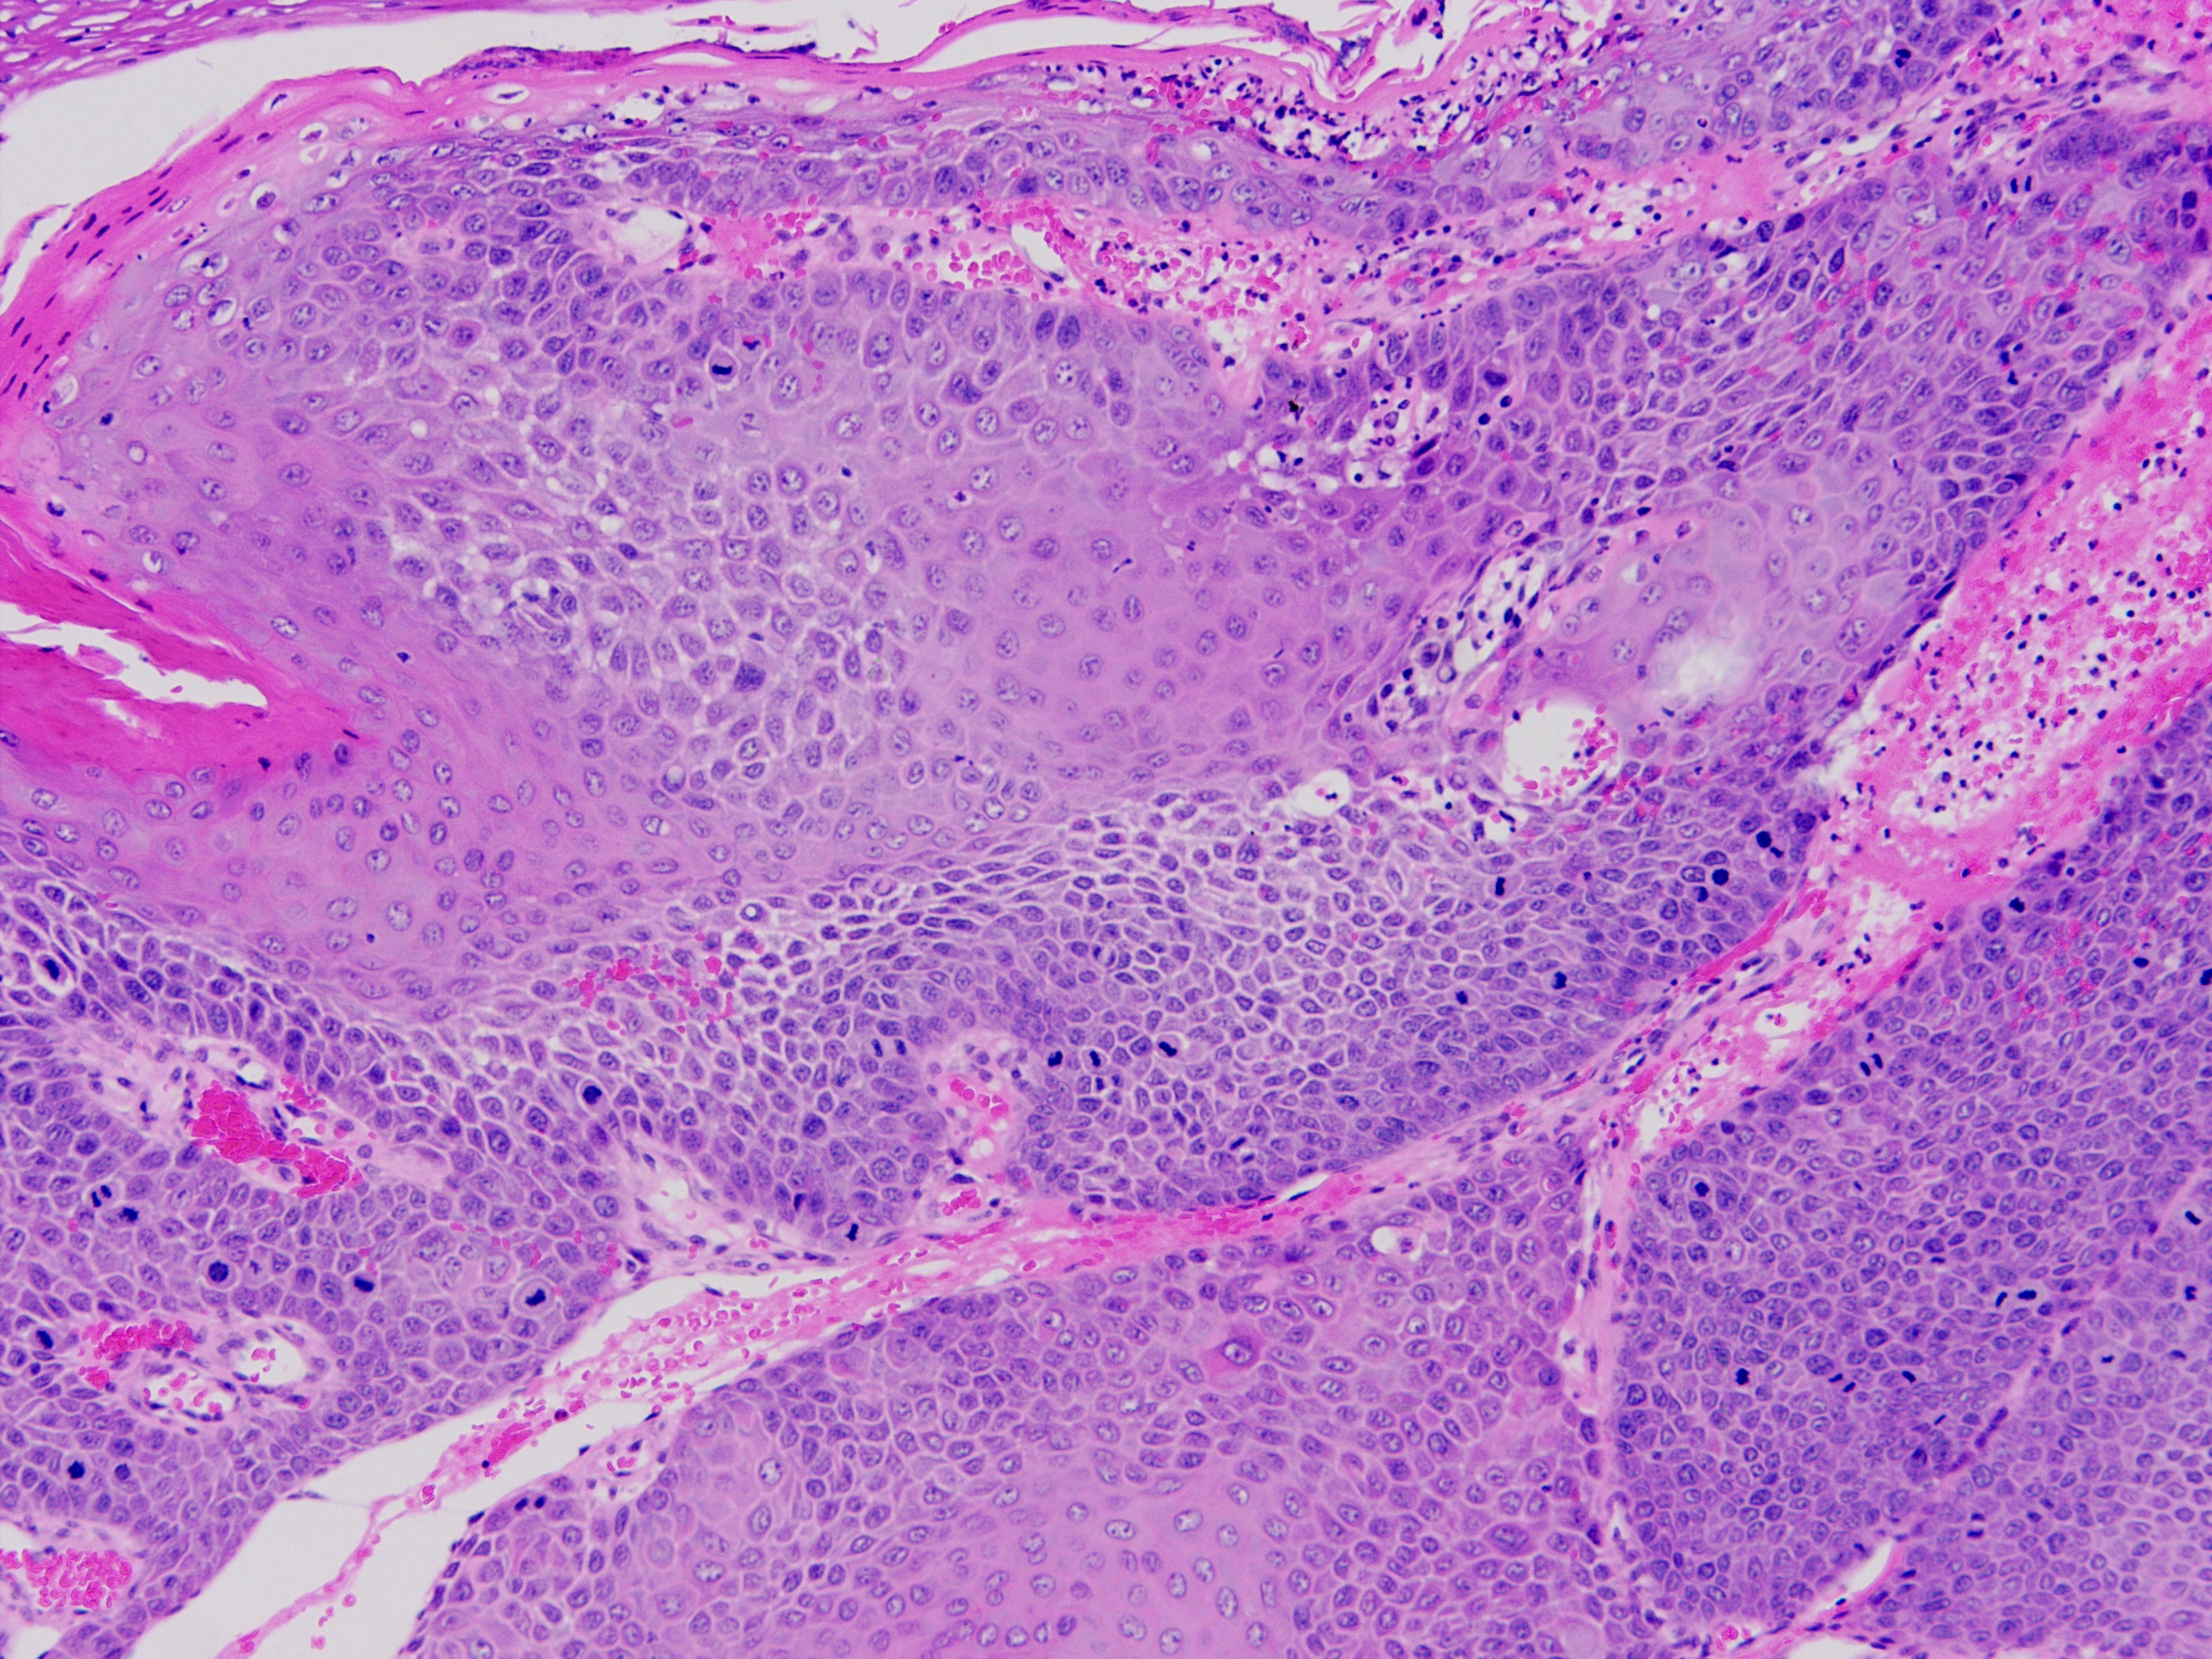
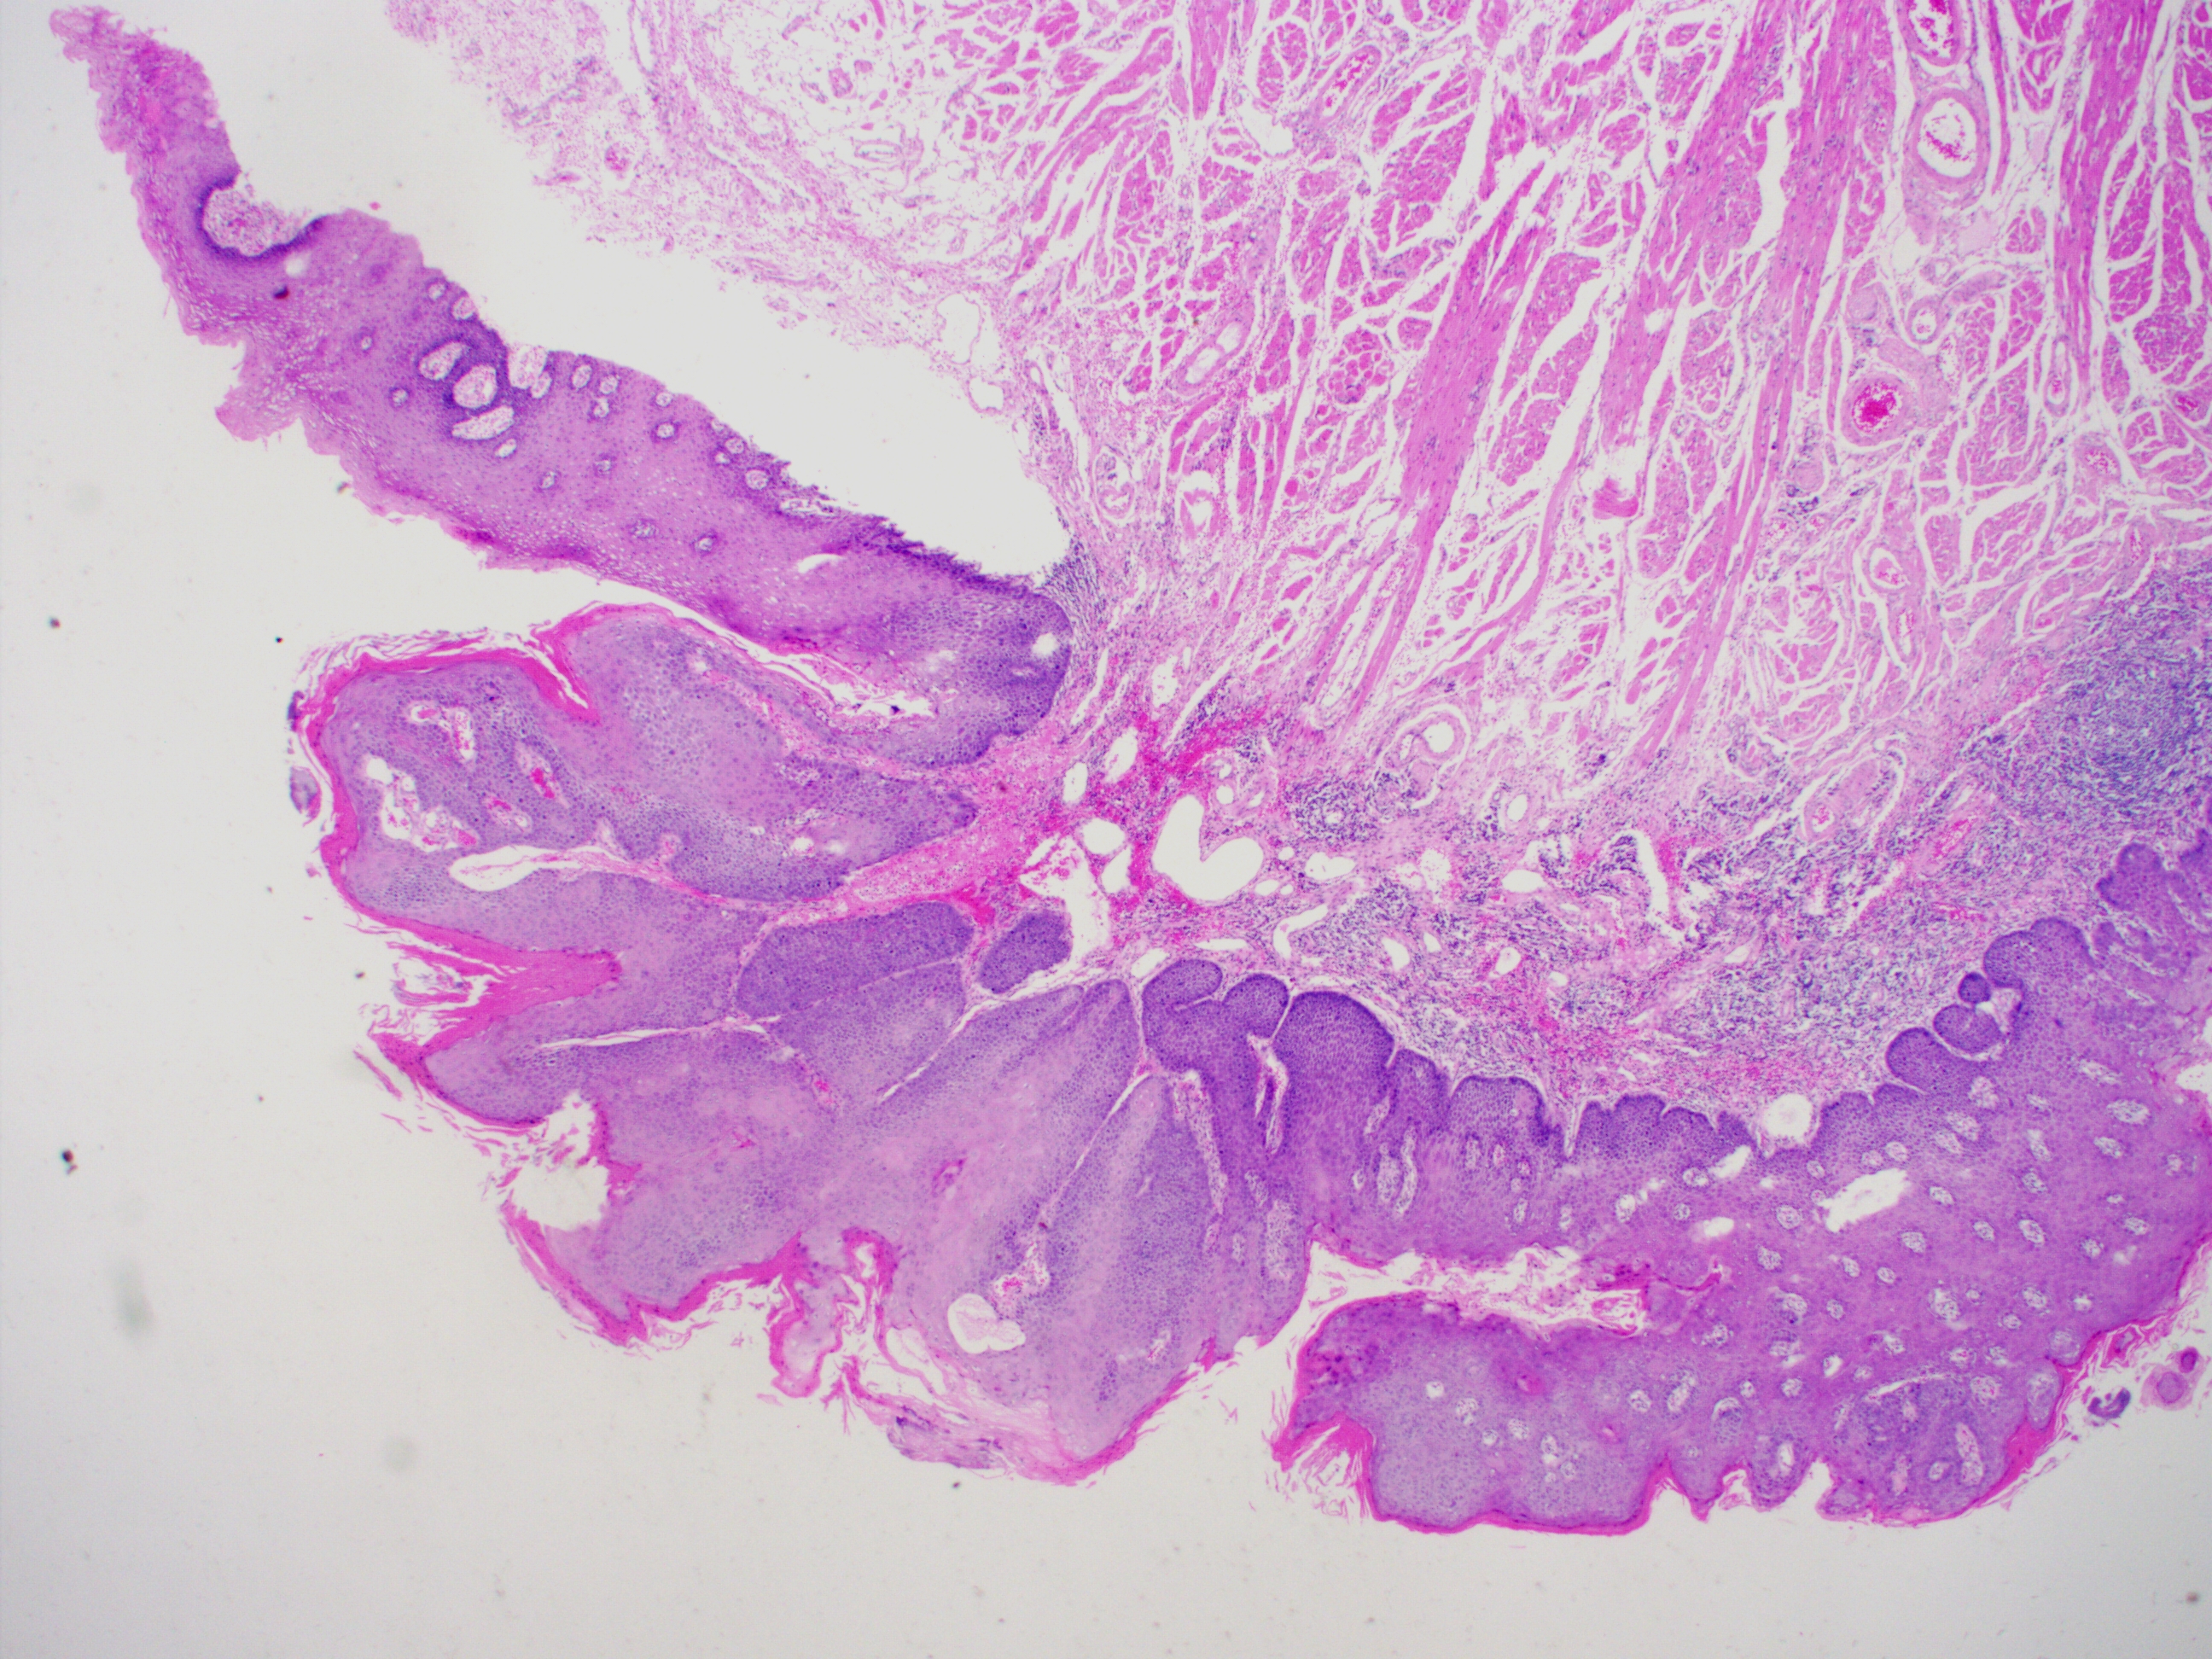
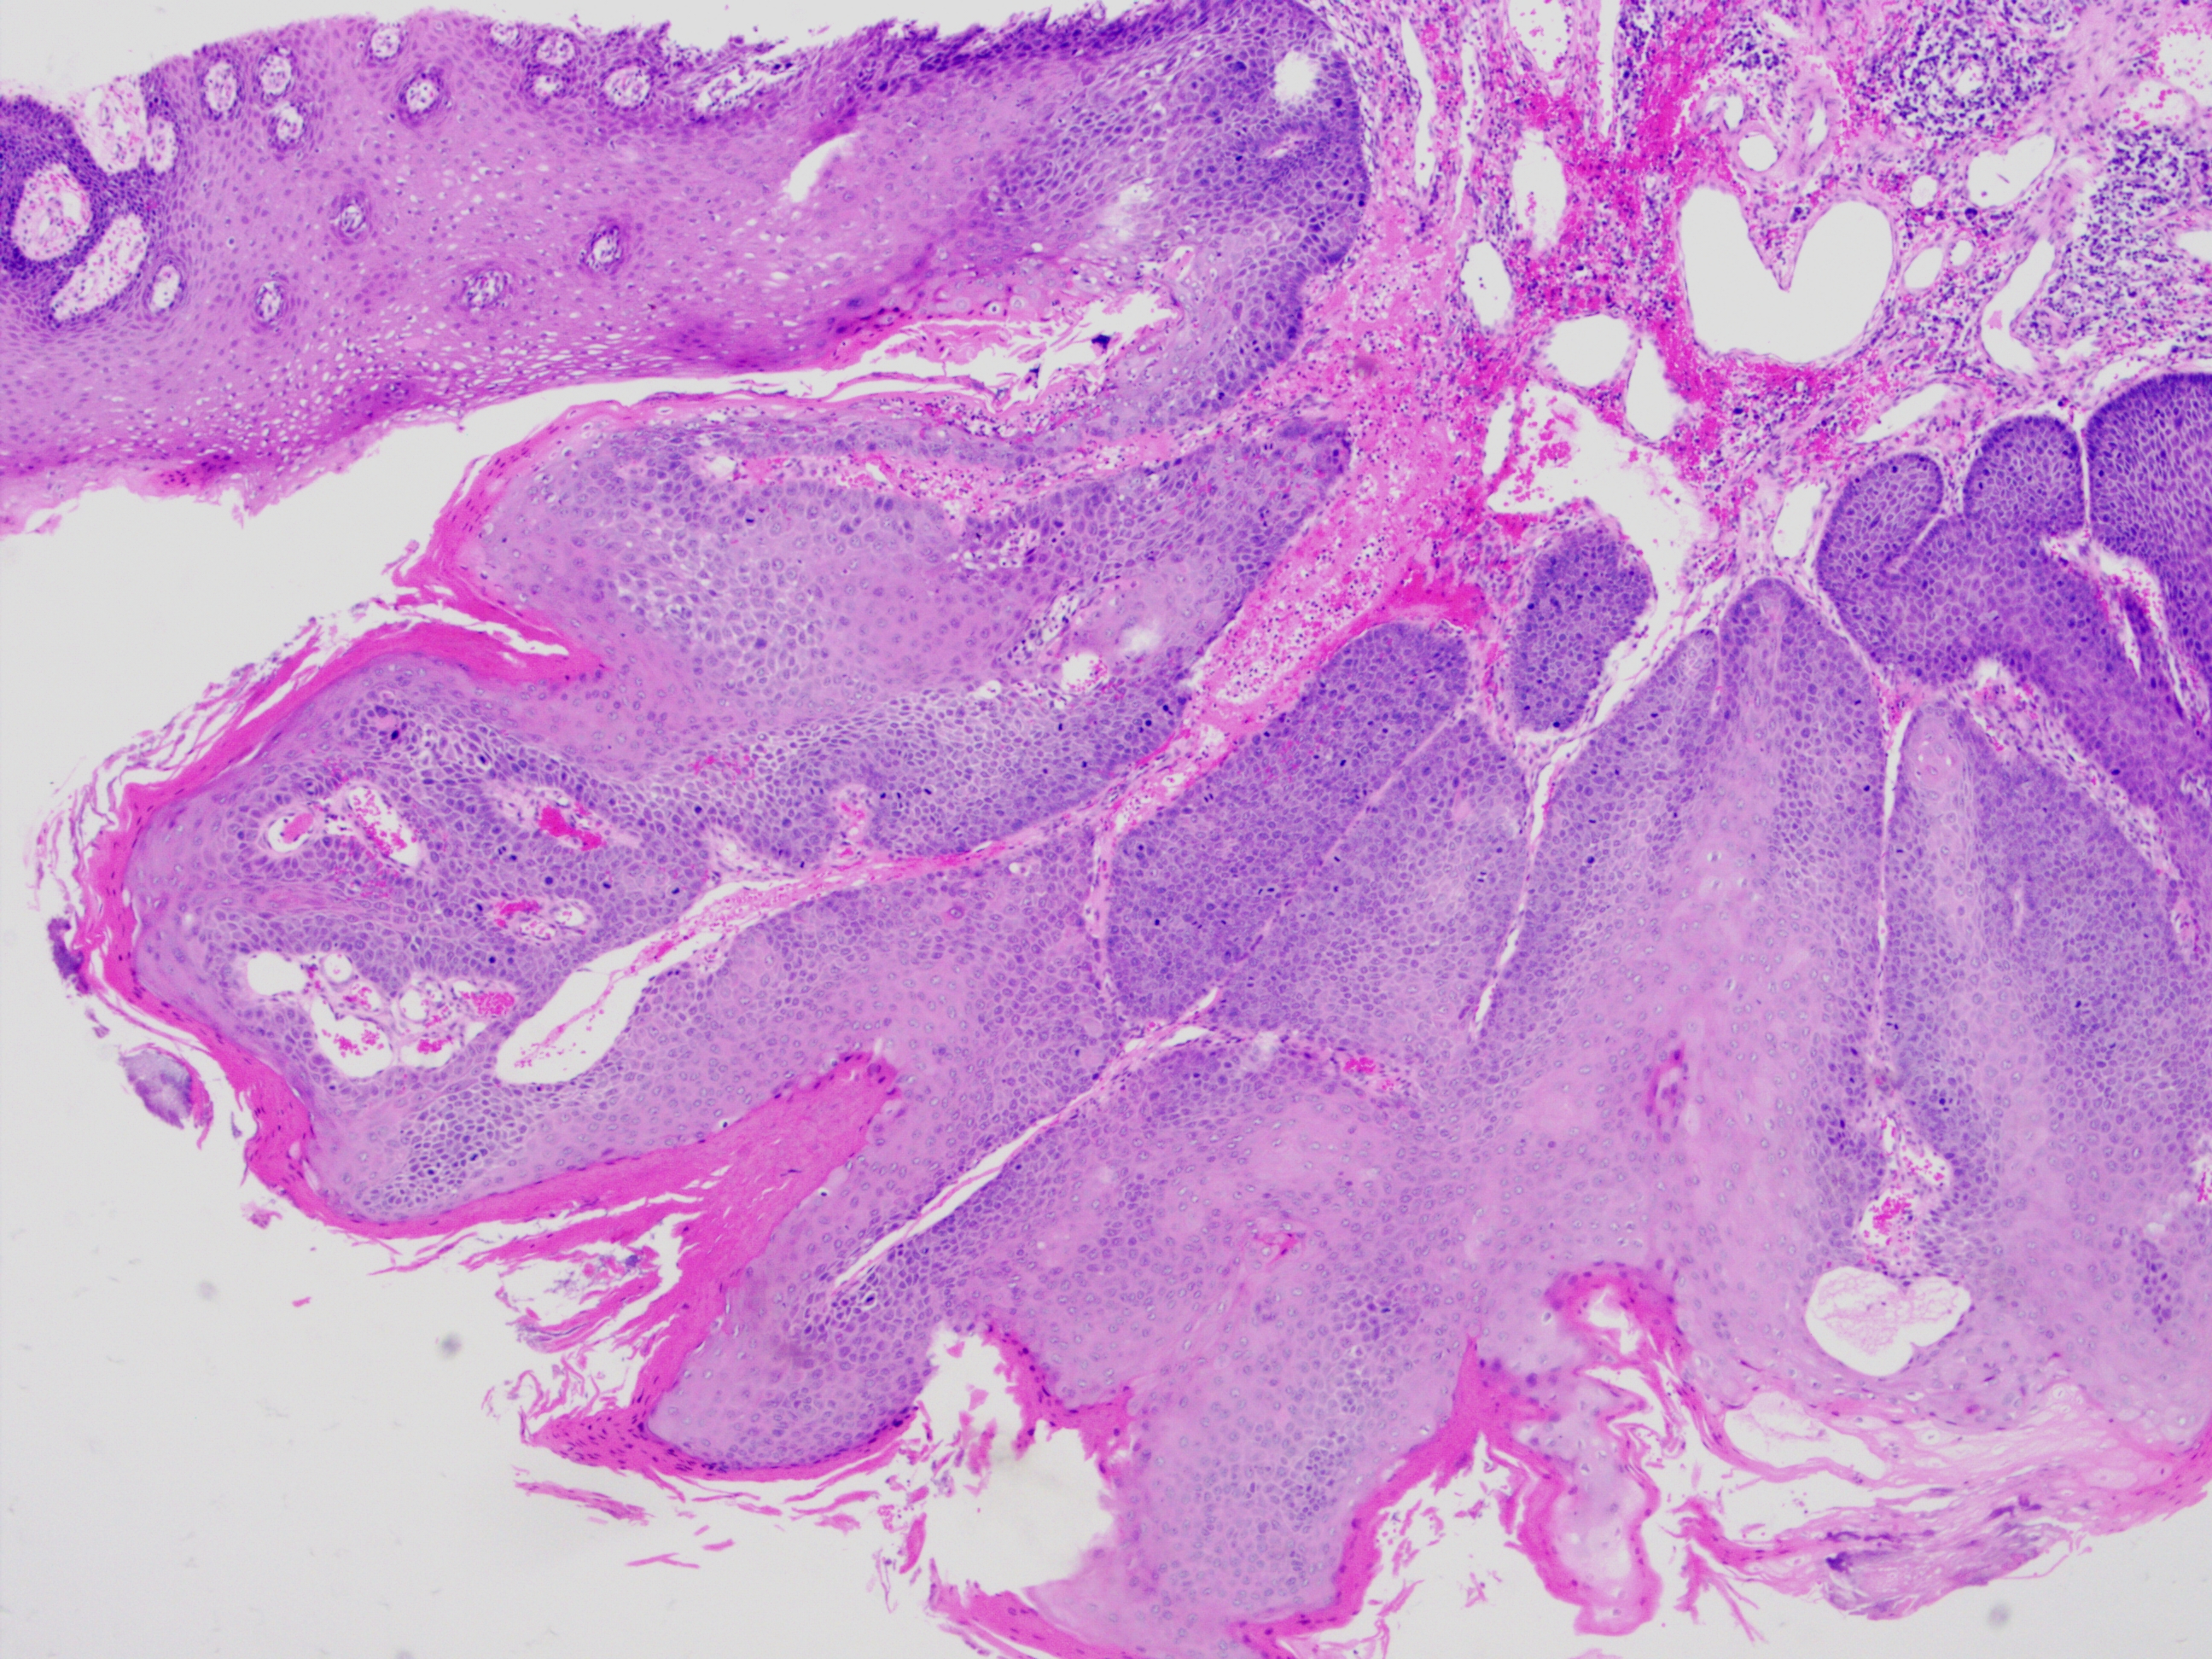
H&E section from the tongue showing the tumor with objectives of 10×, 2× and 4×, in that order.
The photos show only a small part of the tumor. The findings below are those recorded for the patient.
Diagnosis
Oral squamous cell carcinoma, well differentiated.
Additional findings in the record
No evidence of vascular invasion, perineural invasion or lymph node metastasis is recorded. The resection margin was recorded as clear of tumor.